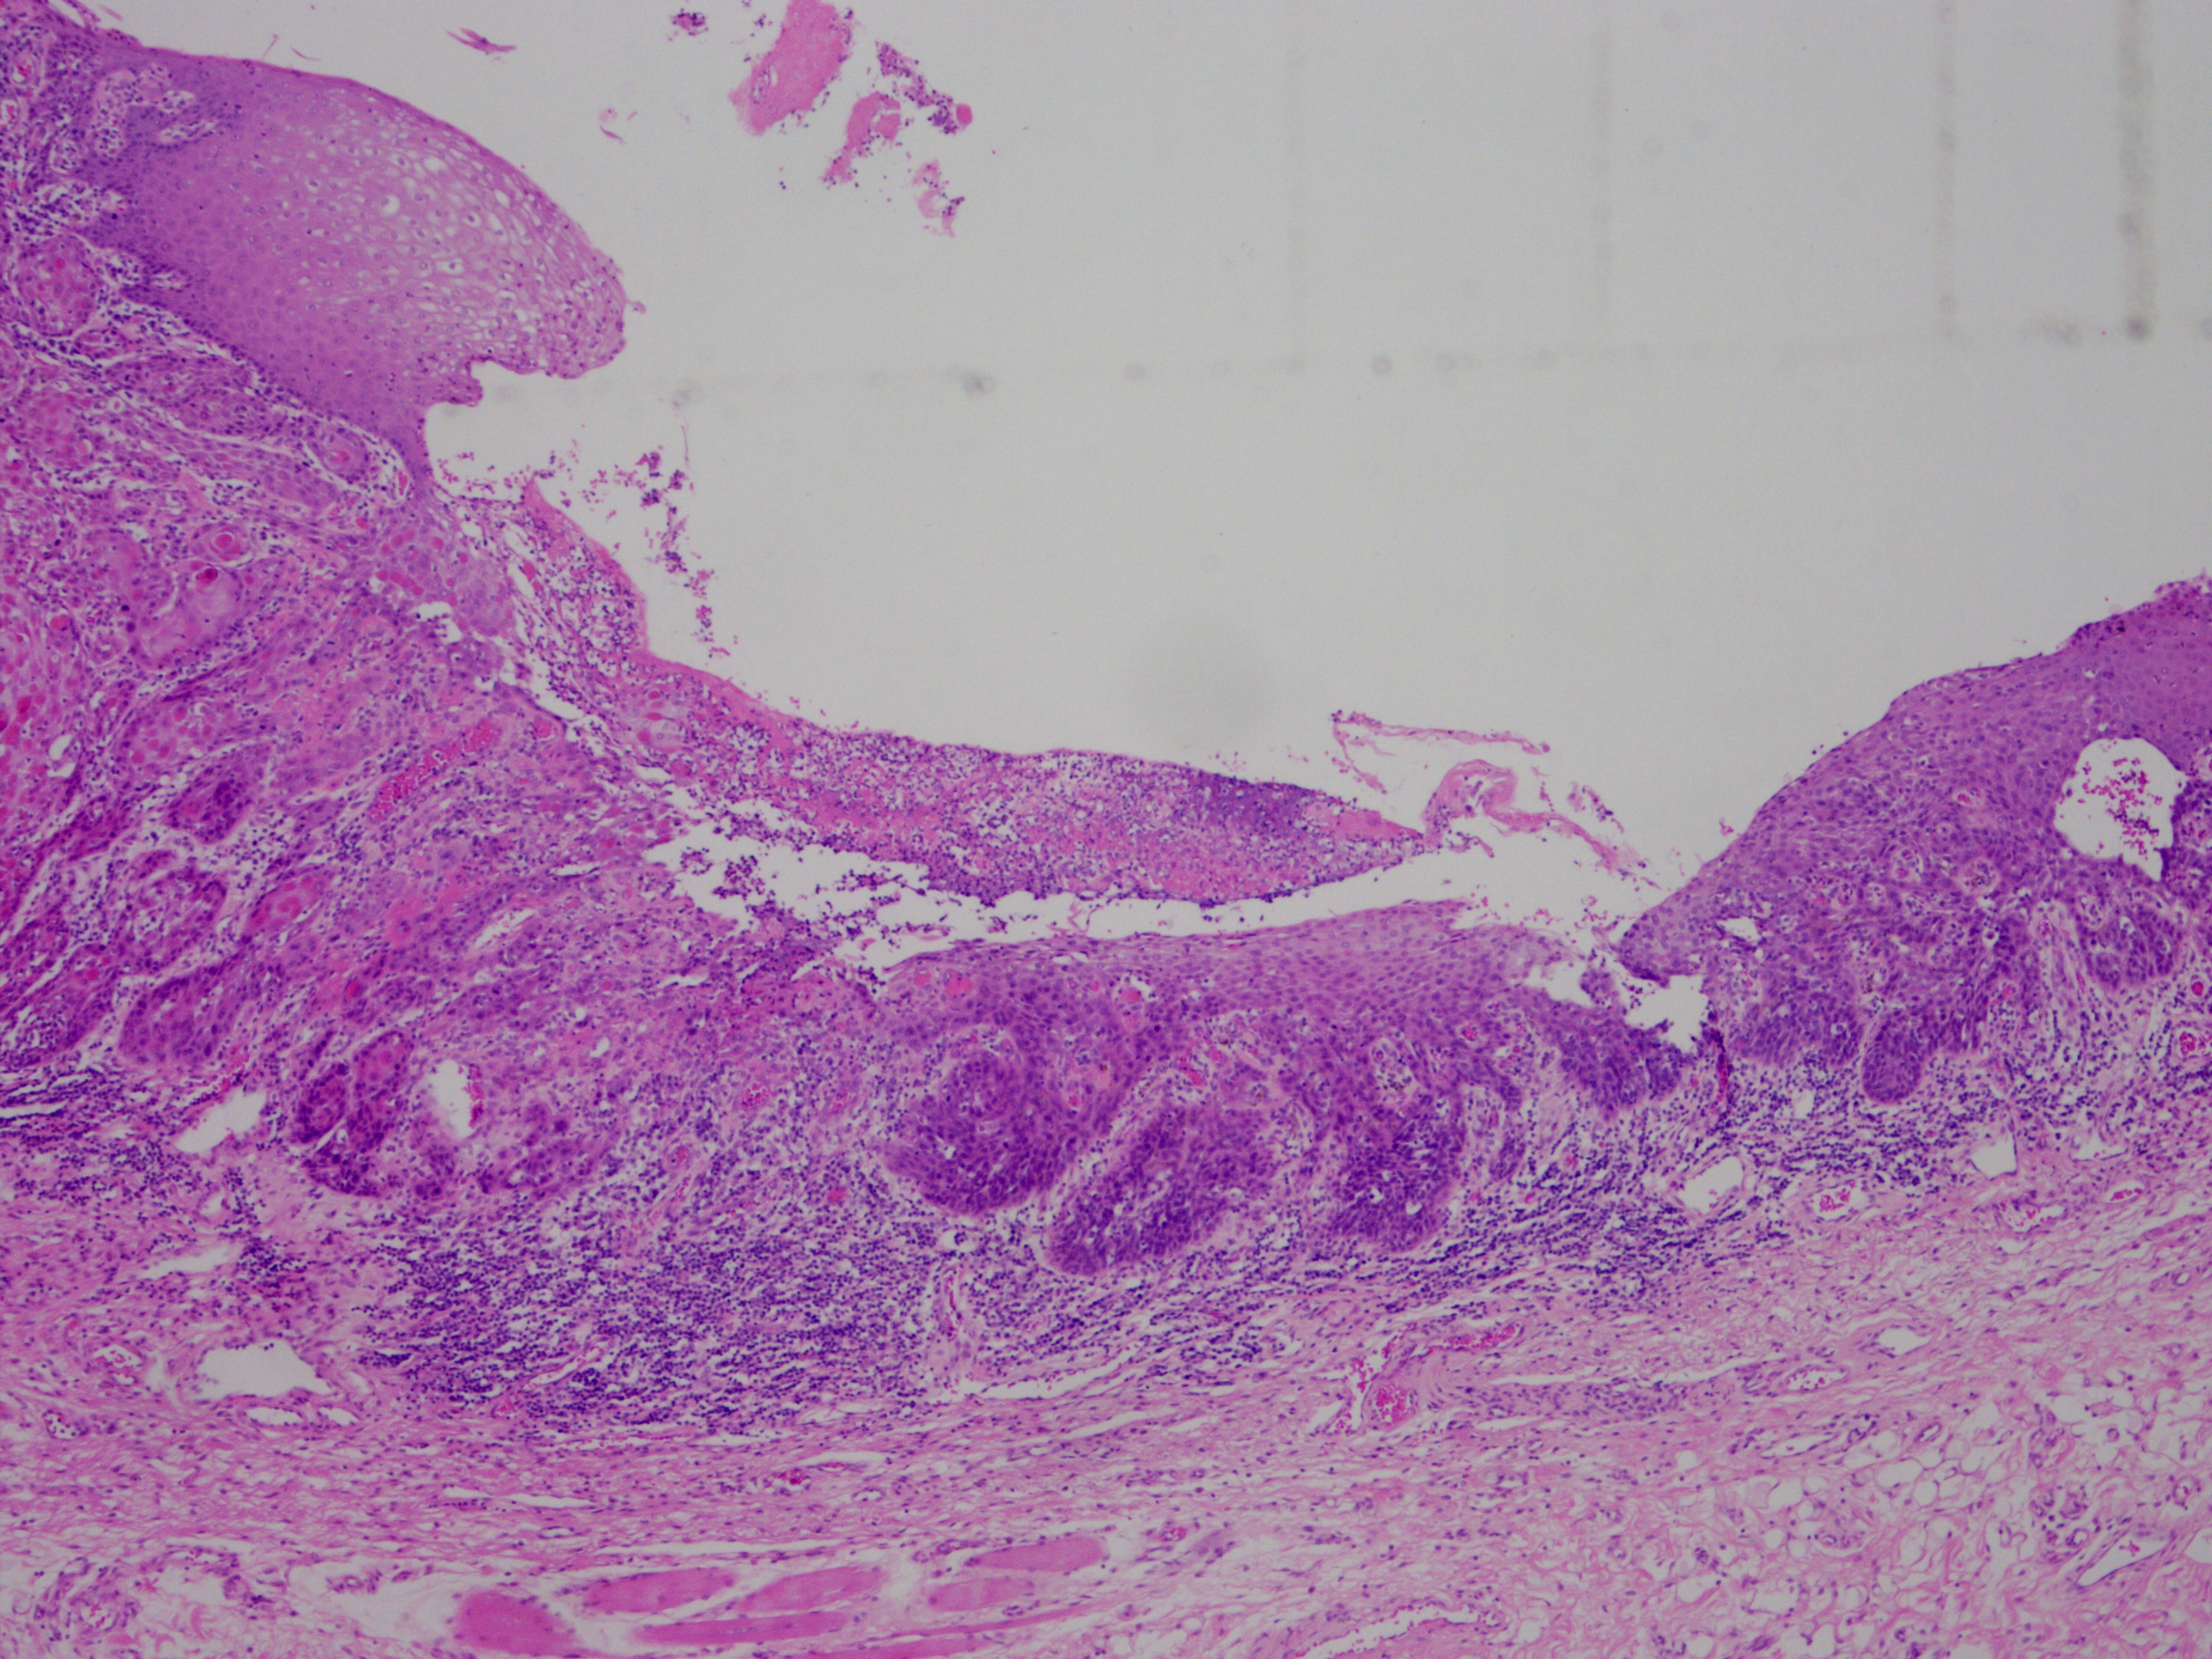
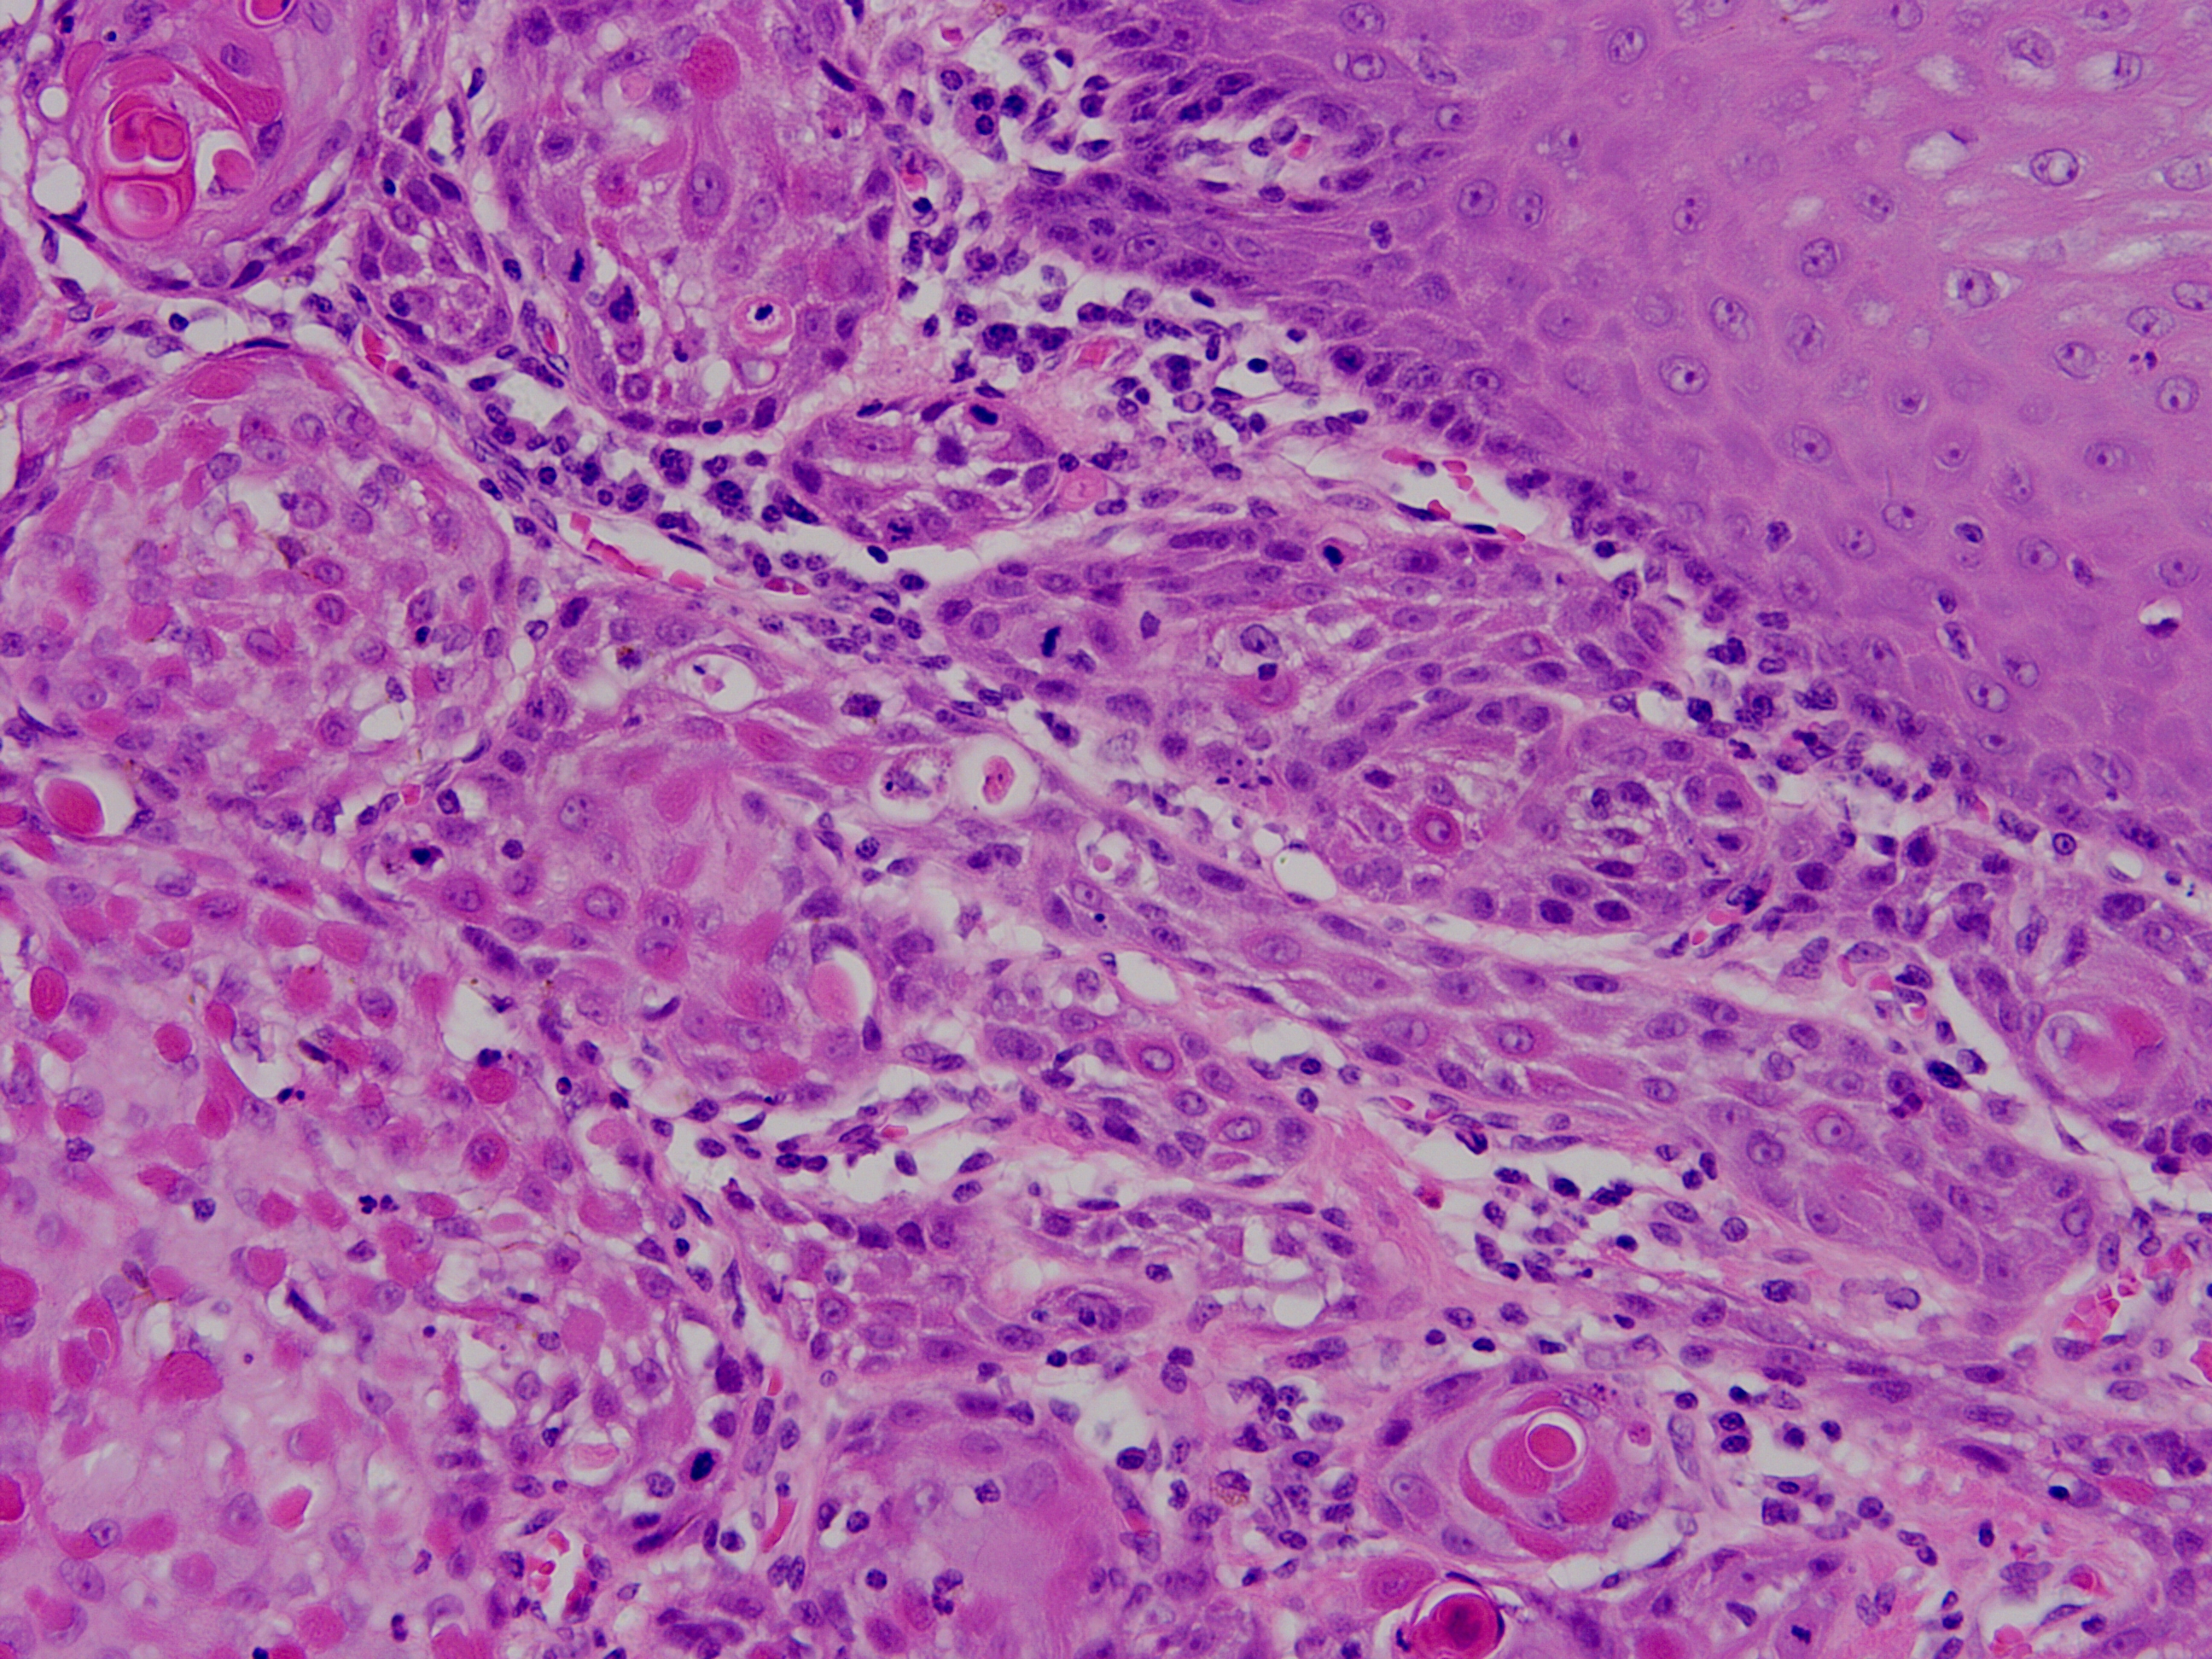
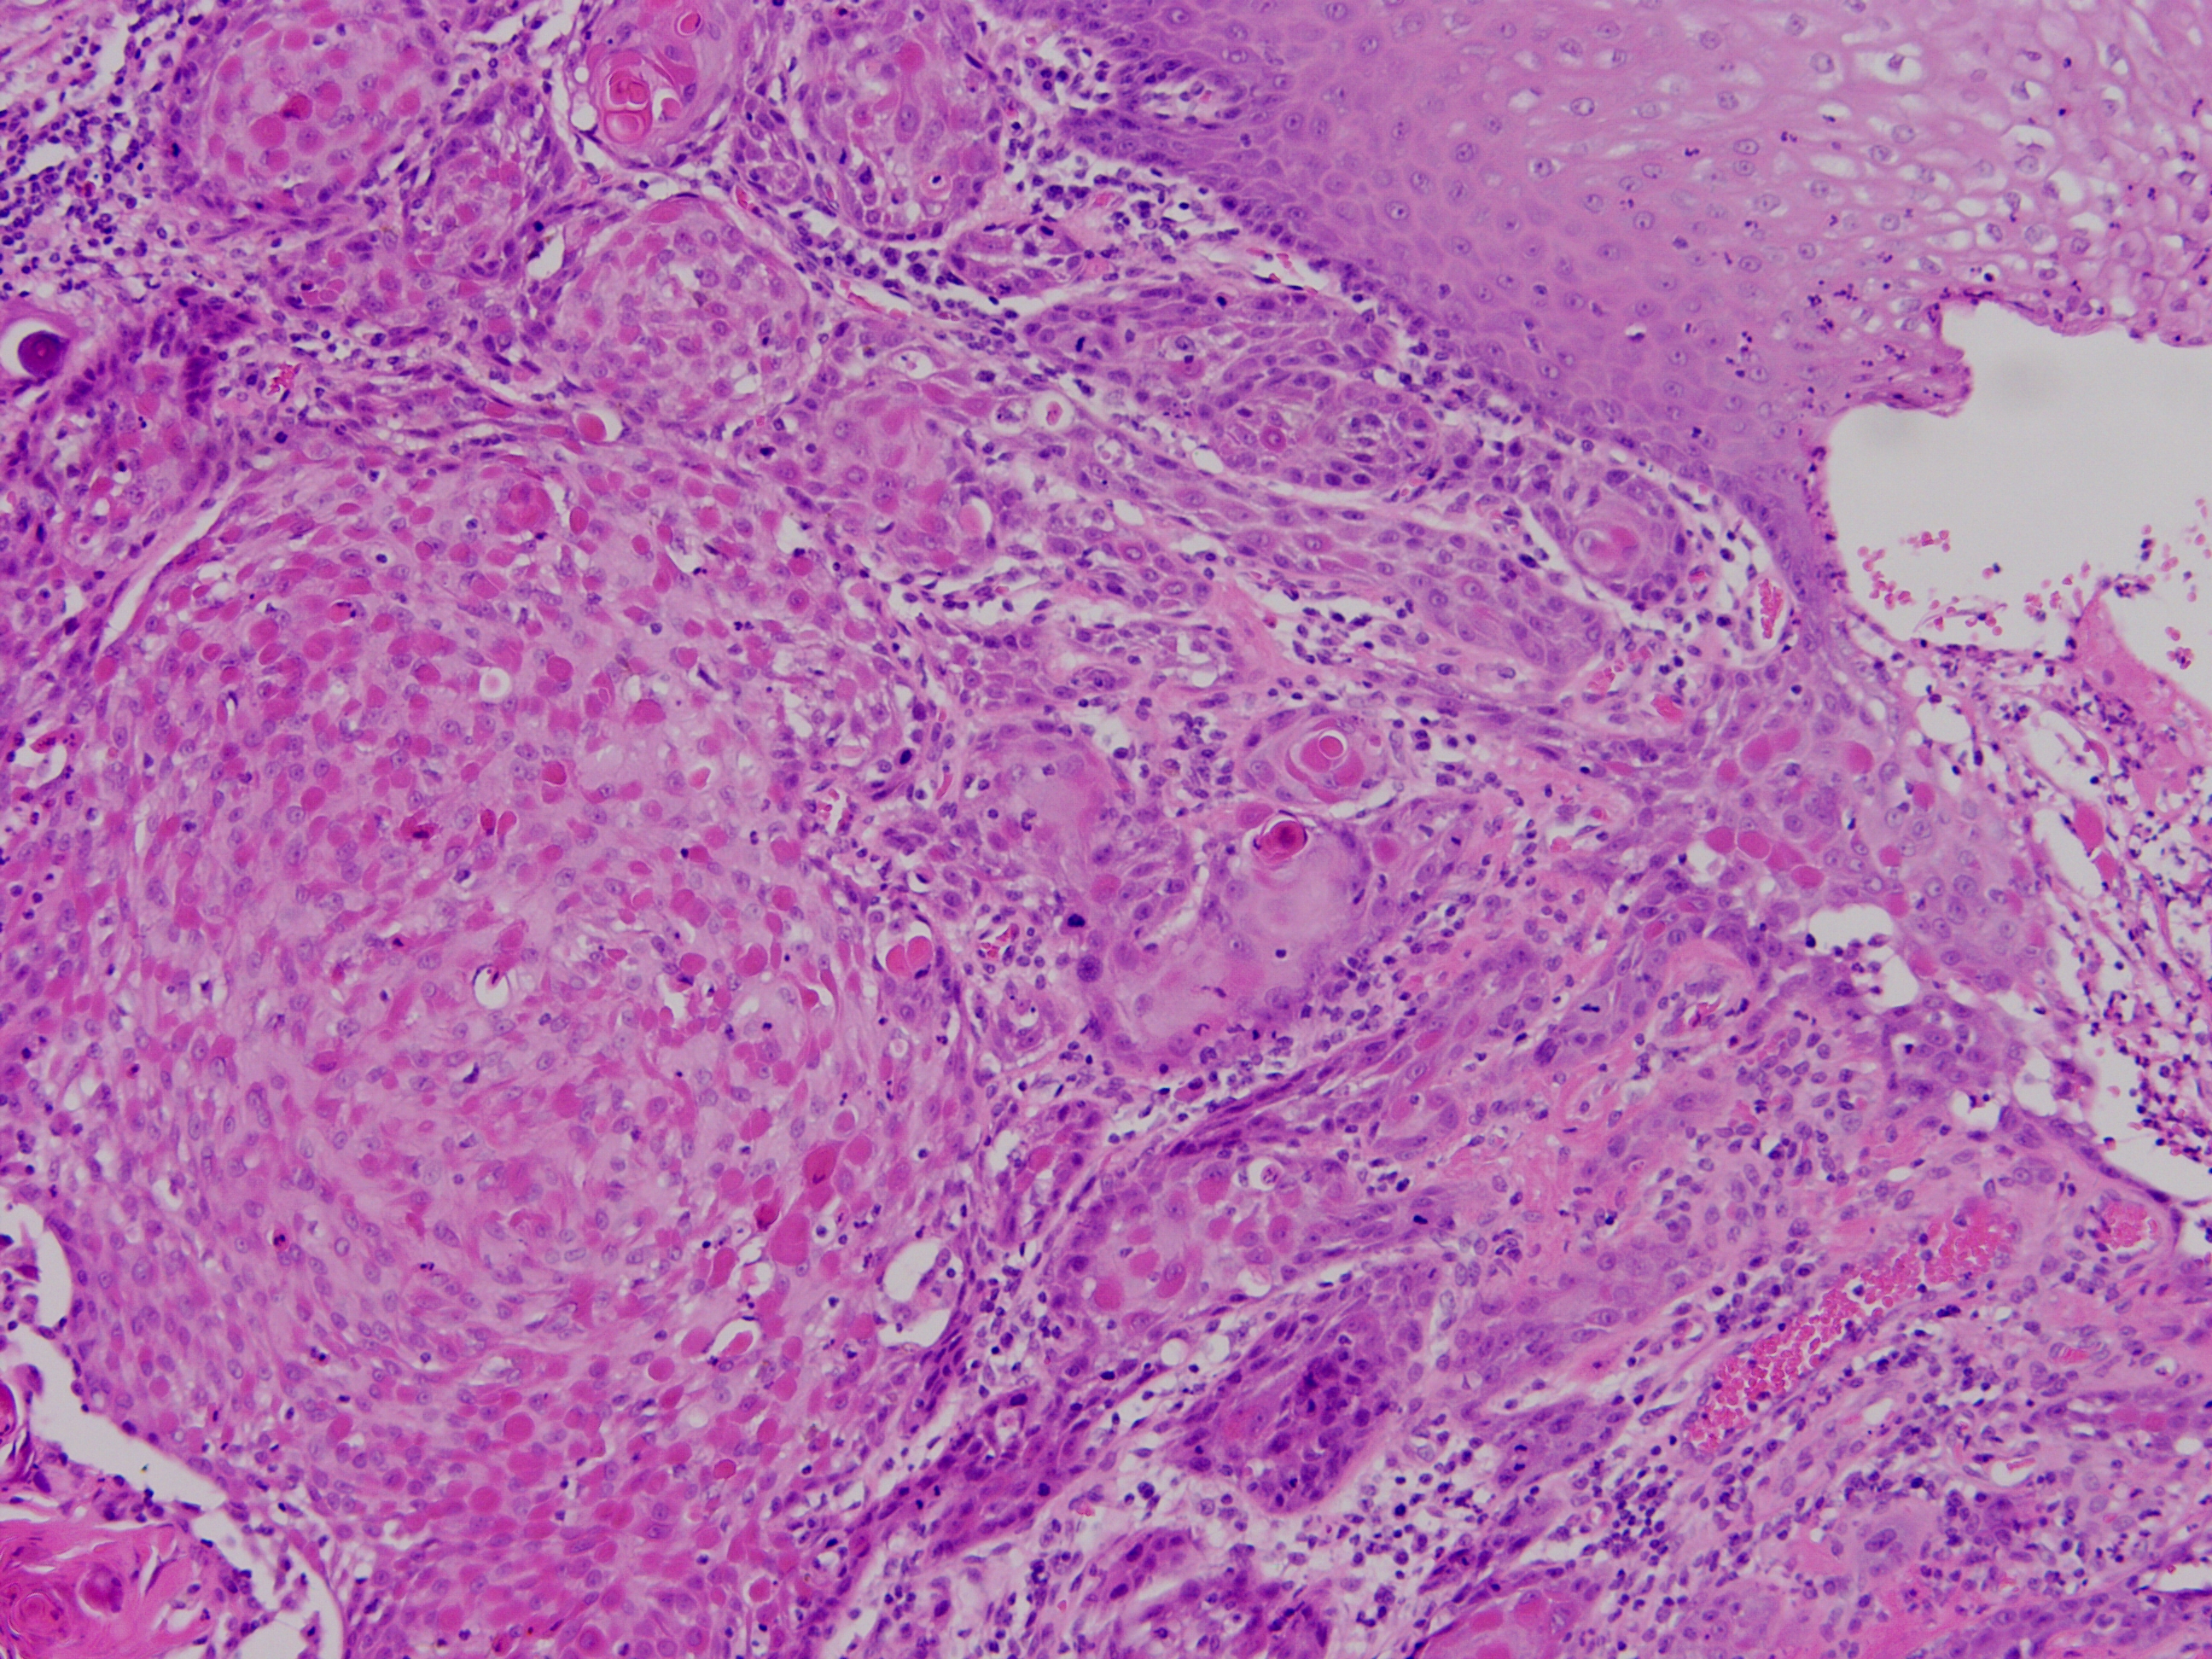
H&E-stained tissue from a patient who had surgery for a lesion of the gingiva or jaw. The photos show the tumor using 4x, 20x and 10x objectives, in that order.
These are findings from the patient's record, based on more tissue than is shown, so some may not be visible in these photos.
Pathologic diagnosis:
Oral squamous cell carcinoma, well differentiated.
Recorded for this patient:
No evidence of vascular invasion, perineural invasion (PNI) or regional lymph node metastasis is recorded. The resection margin was recorded as negative.